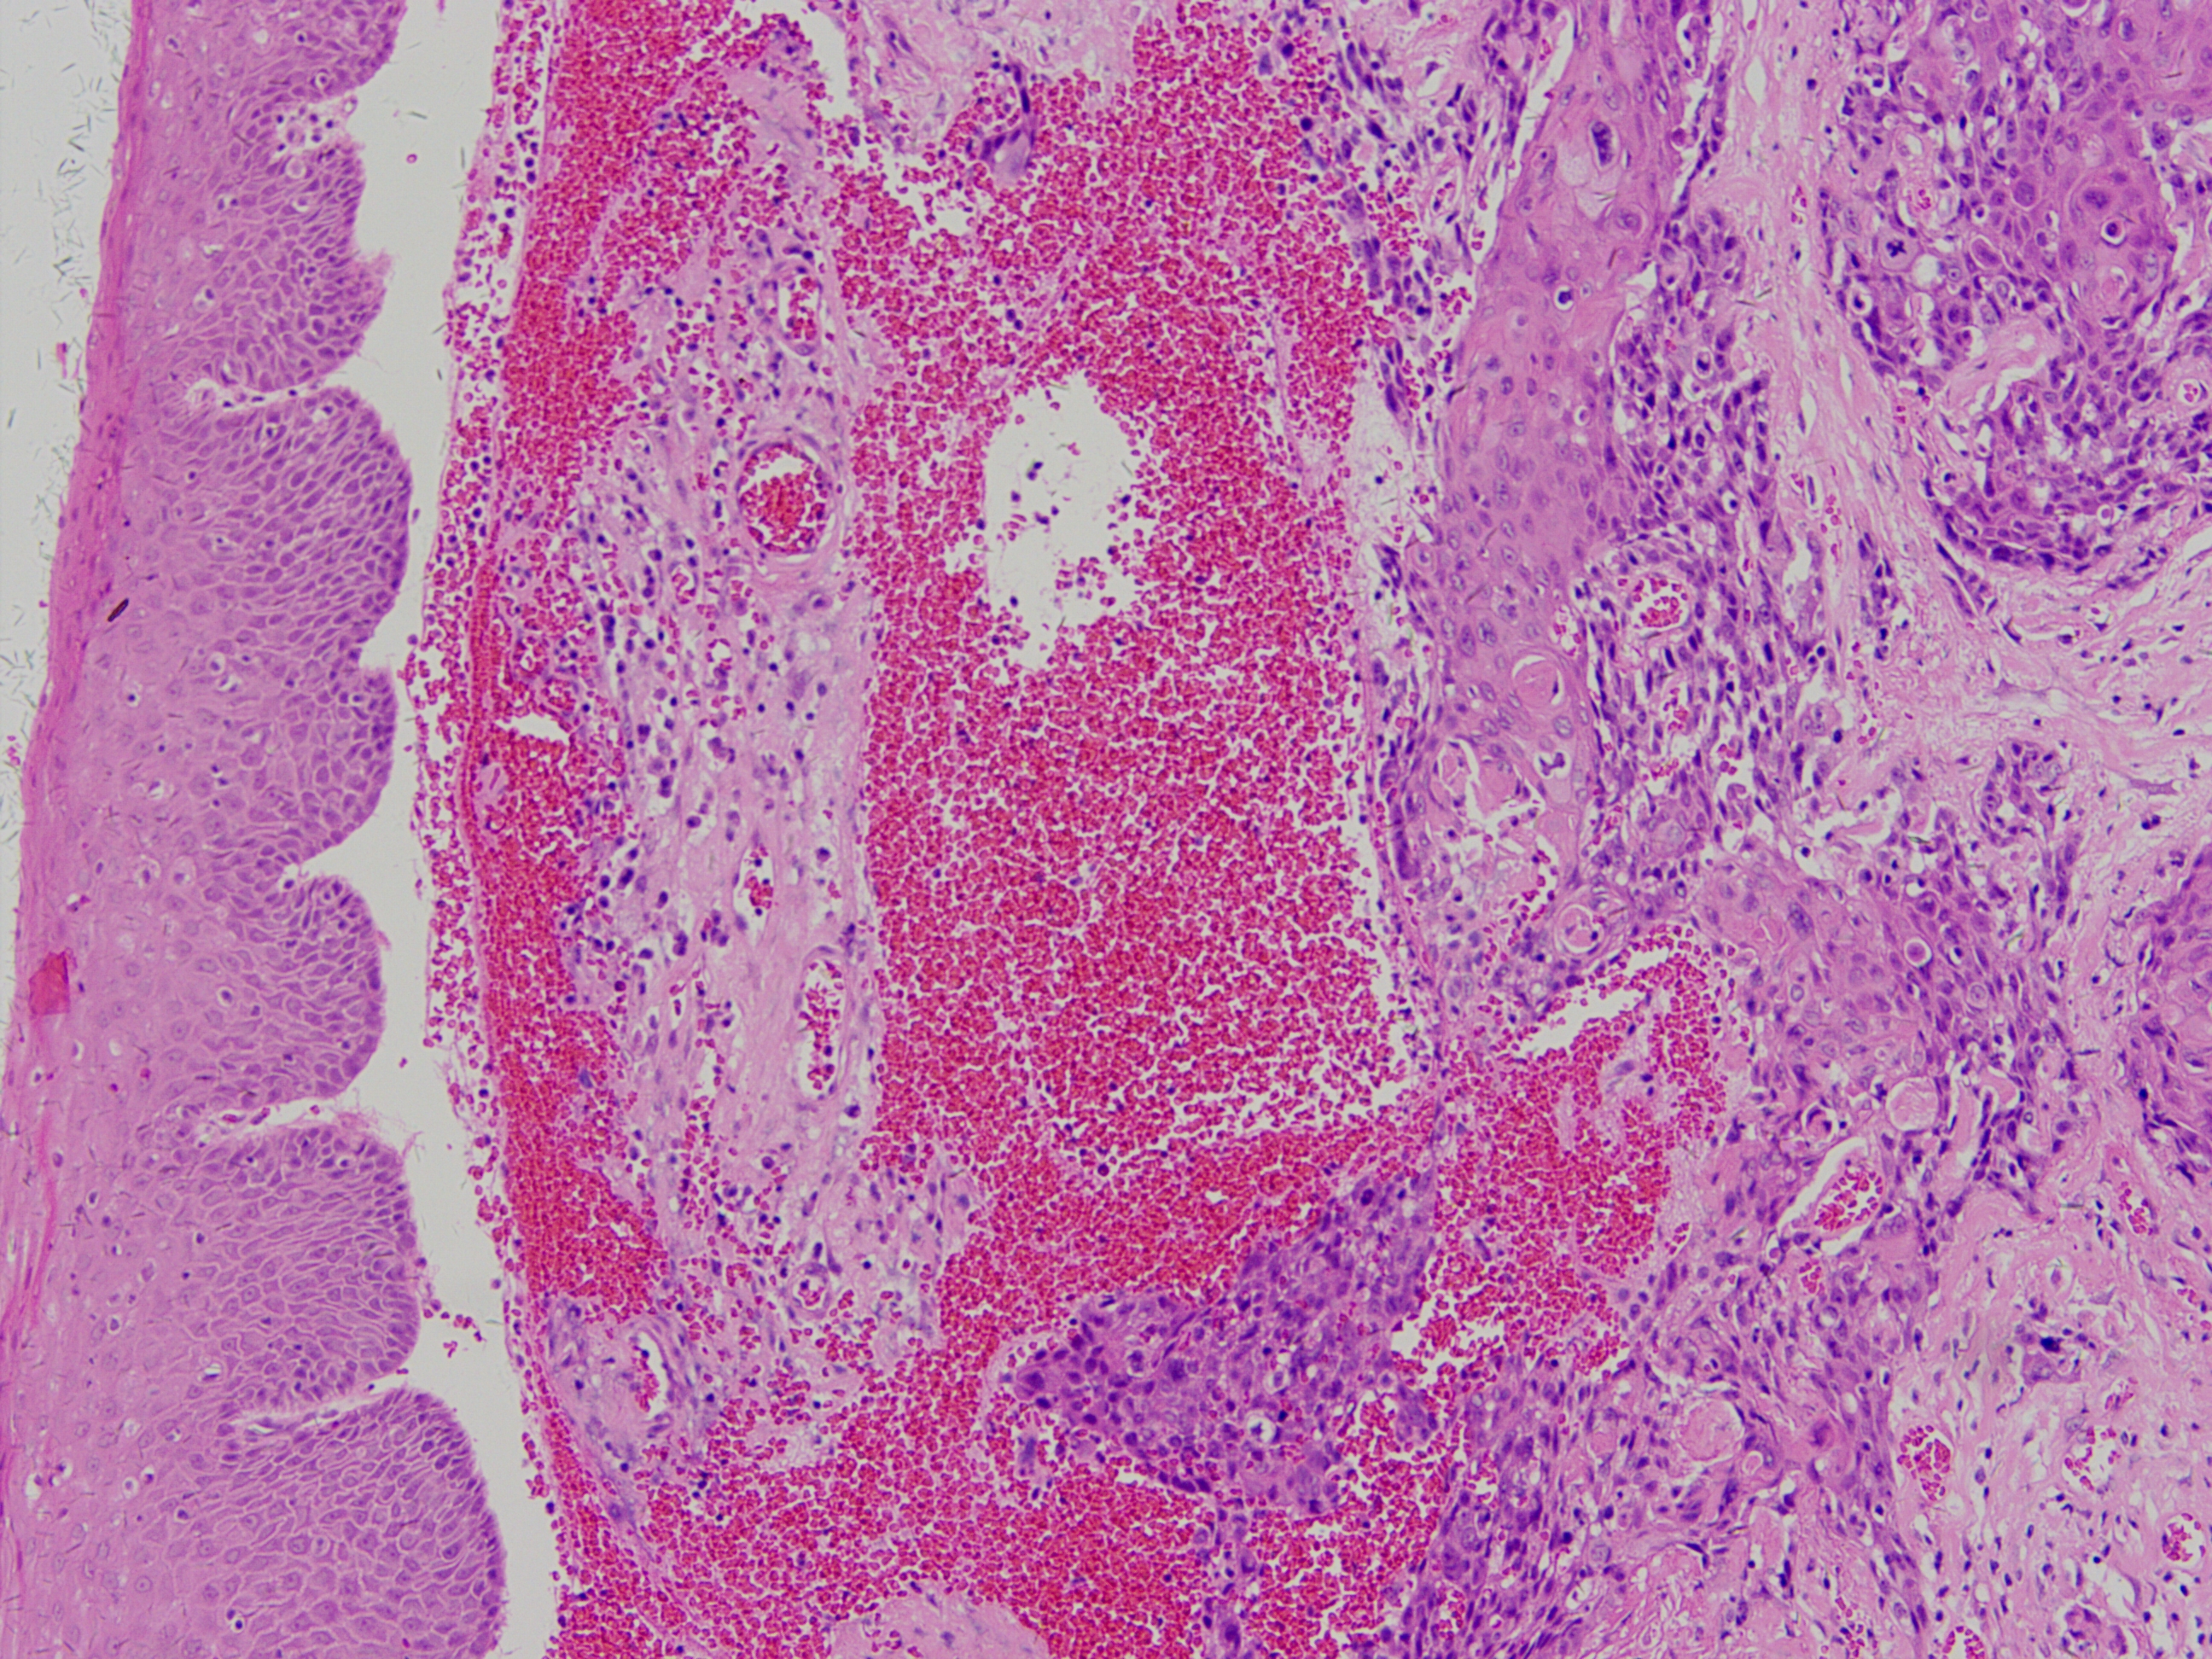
Above: ×100.
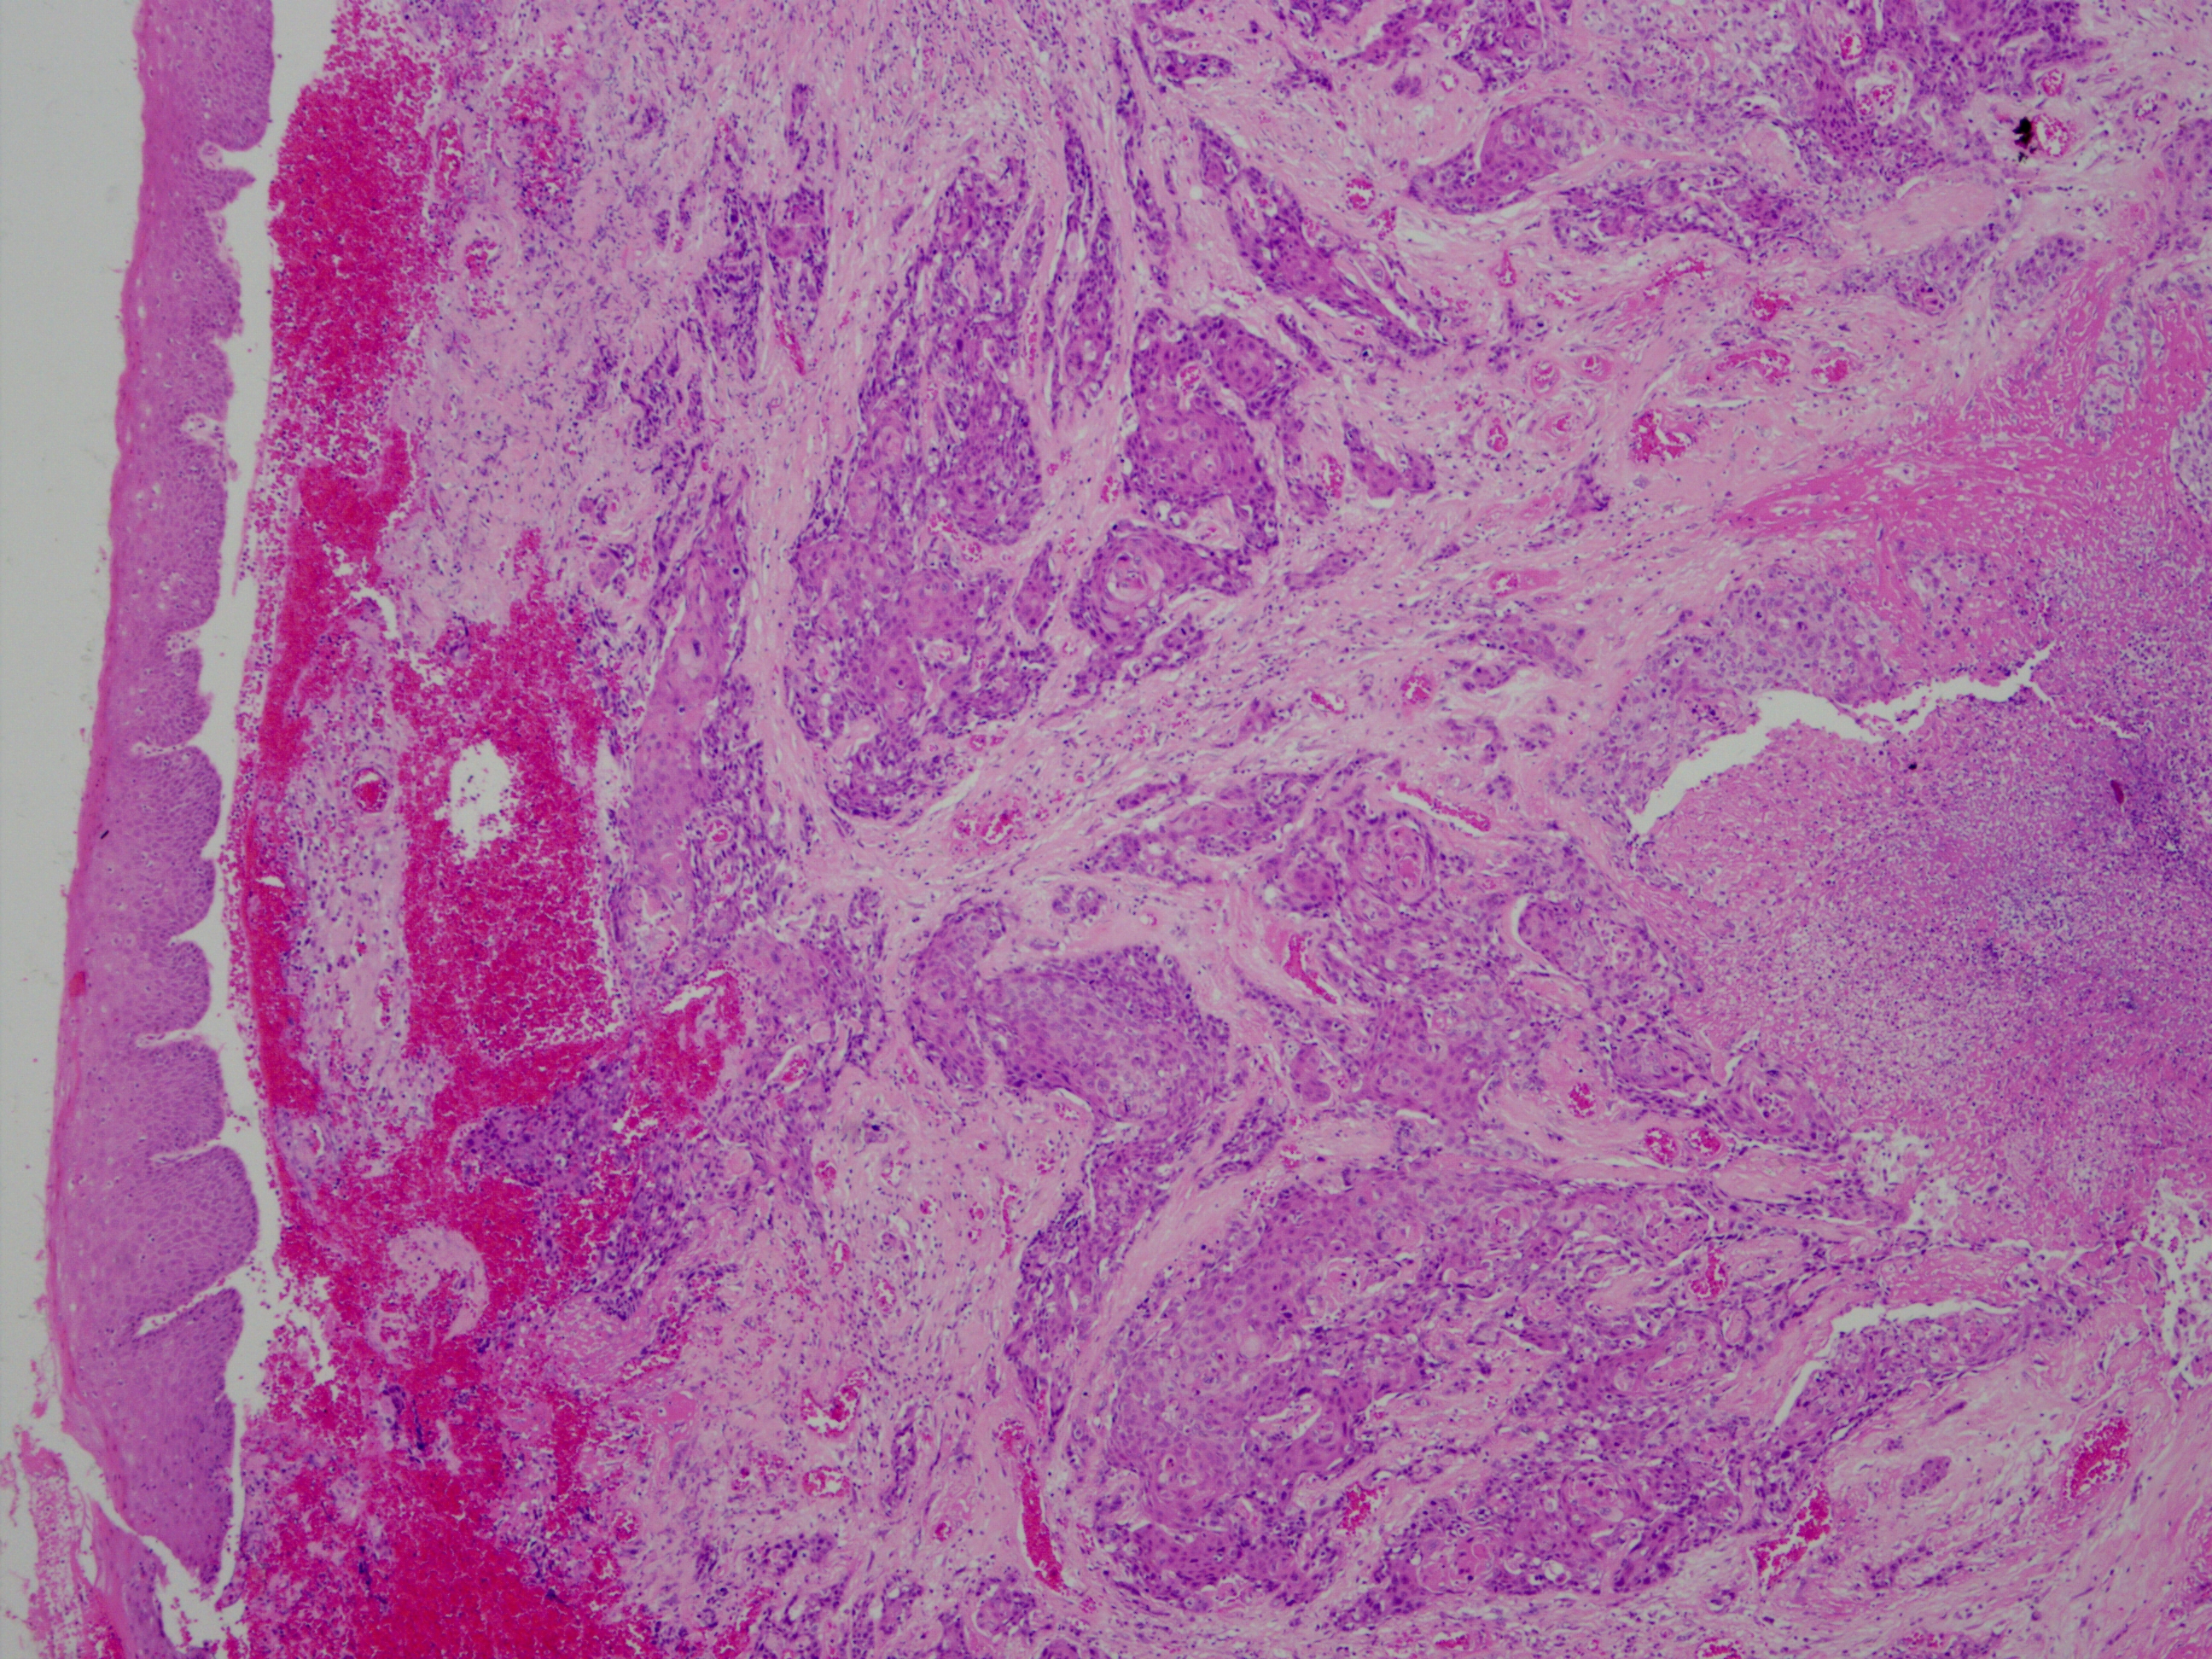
Above: ×40.
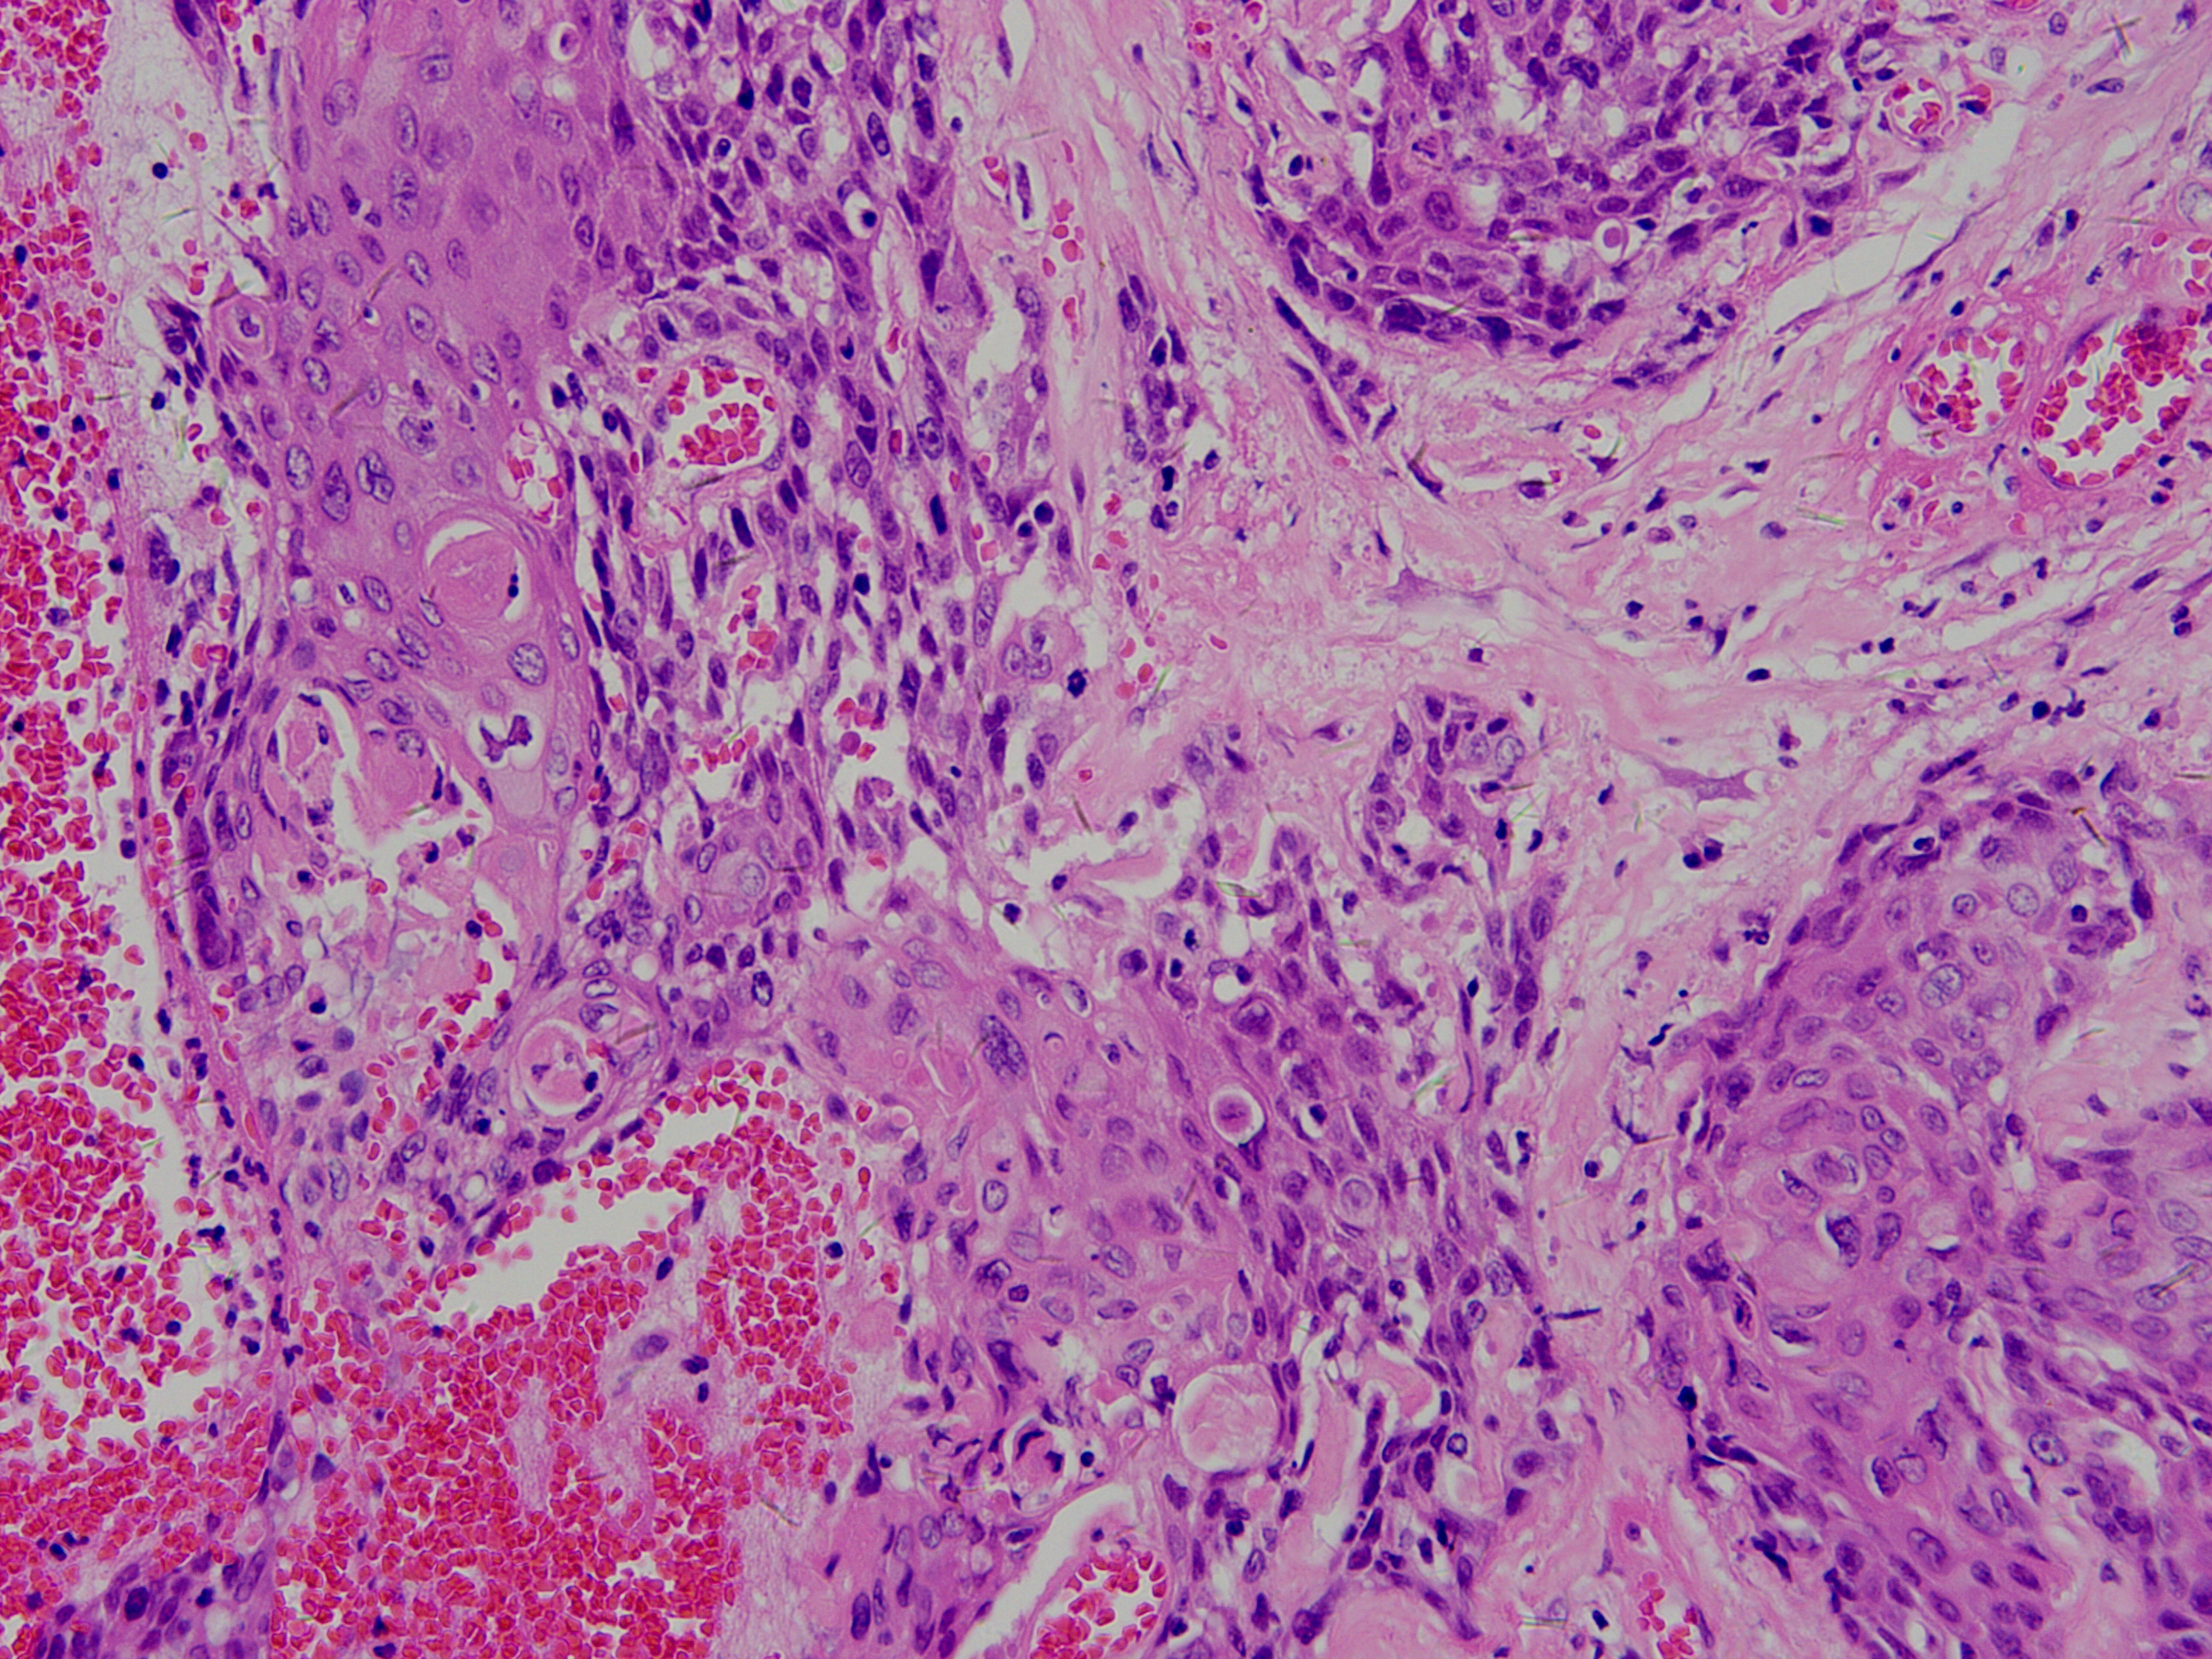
Above: ×200.
Light microscopy, hematoxylin and eosin stain, tissue from the tongue. In view is the tumor.
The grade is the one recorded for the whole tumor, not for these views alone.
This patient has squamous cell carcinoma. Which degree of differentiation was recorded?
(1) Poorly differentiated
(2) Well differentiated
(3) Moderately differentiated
Answer: (3) Moderately differentiated.